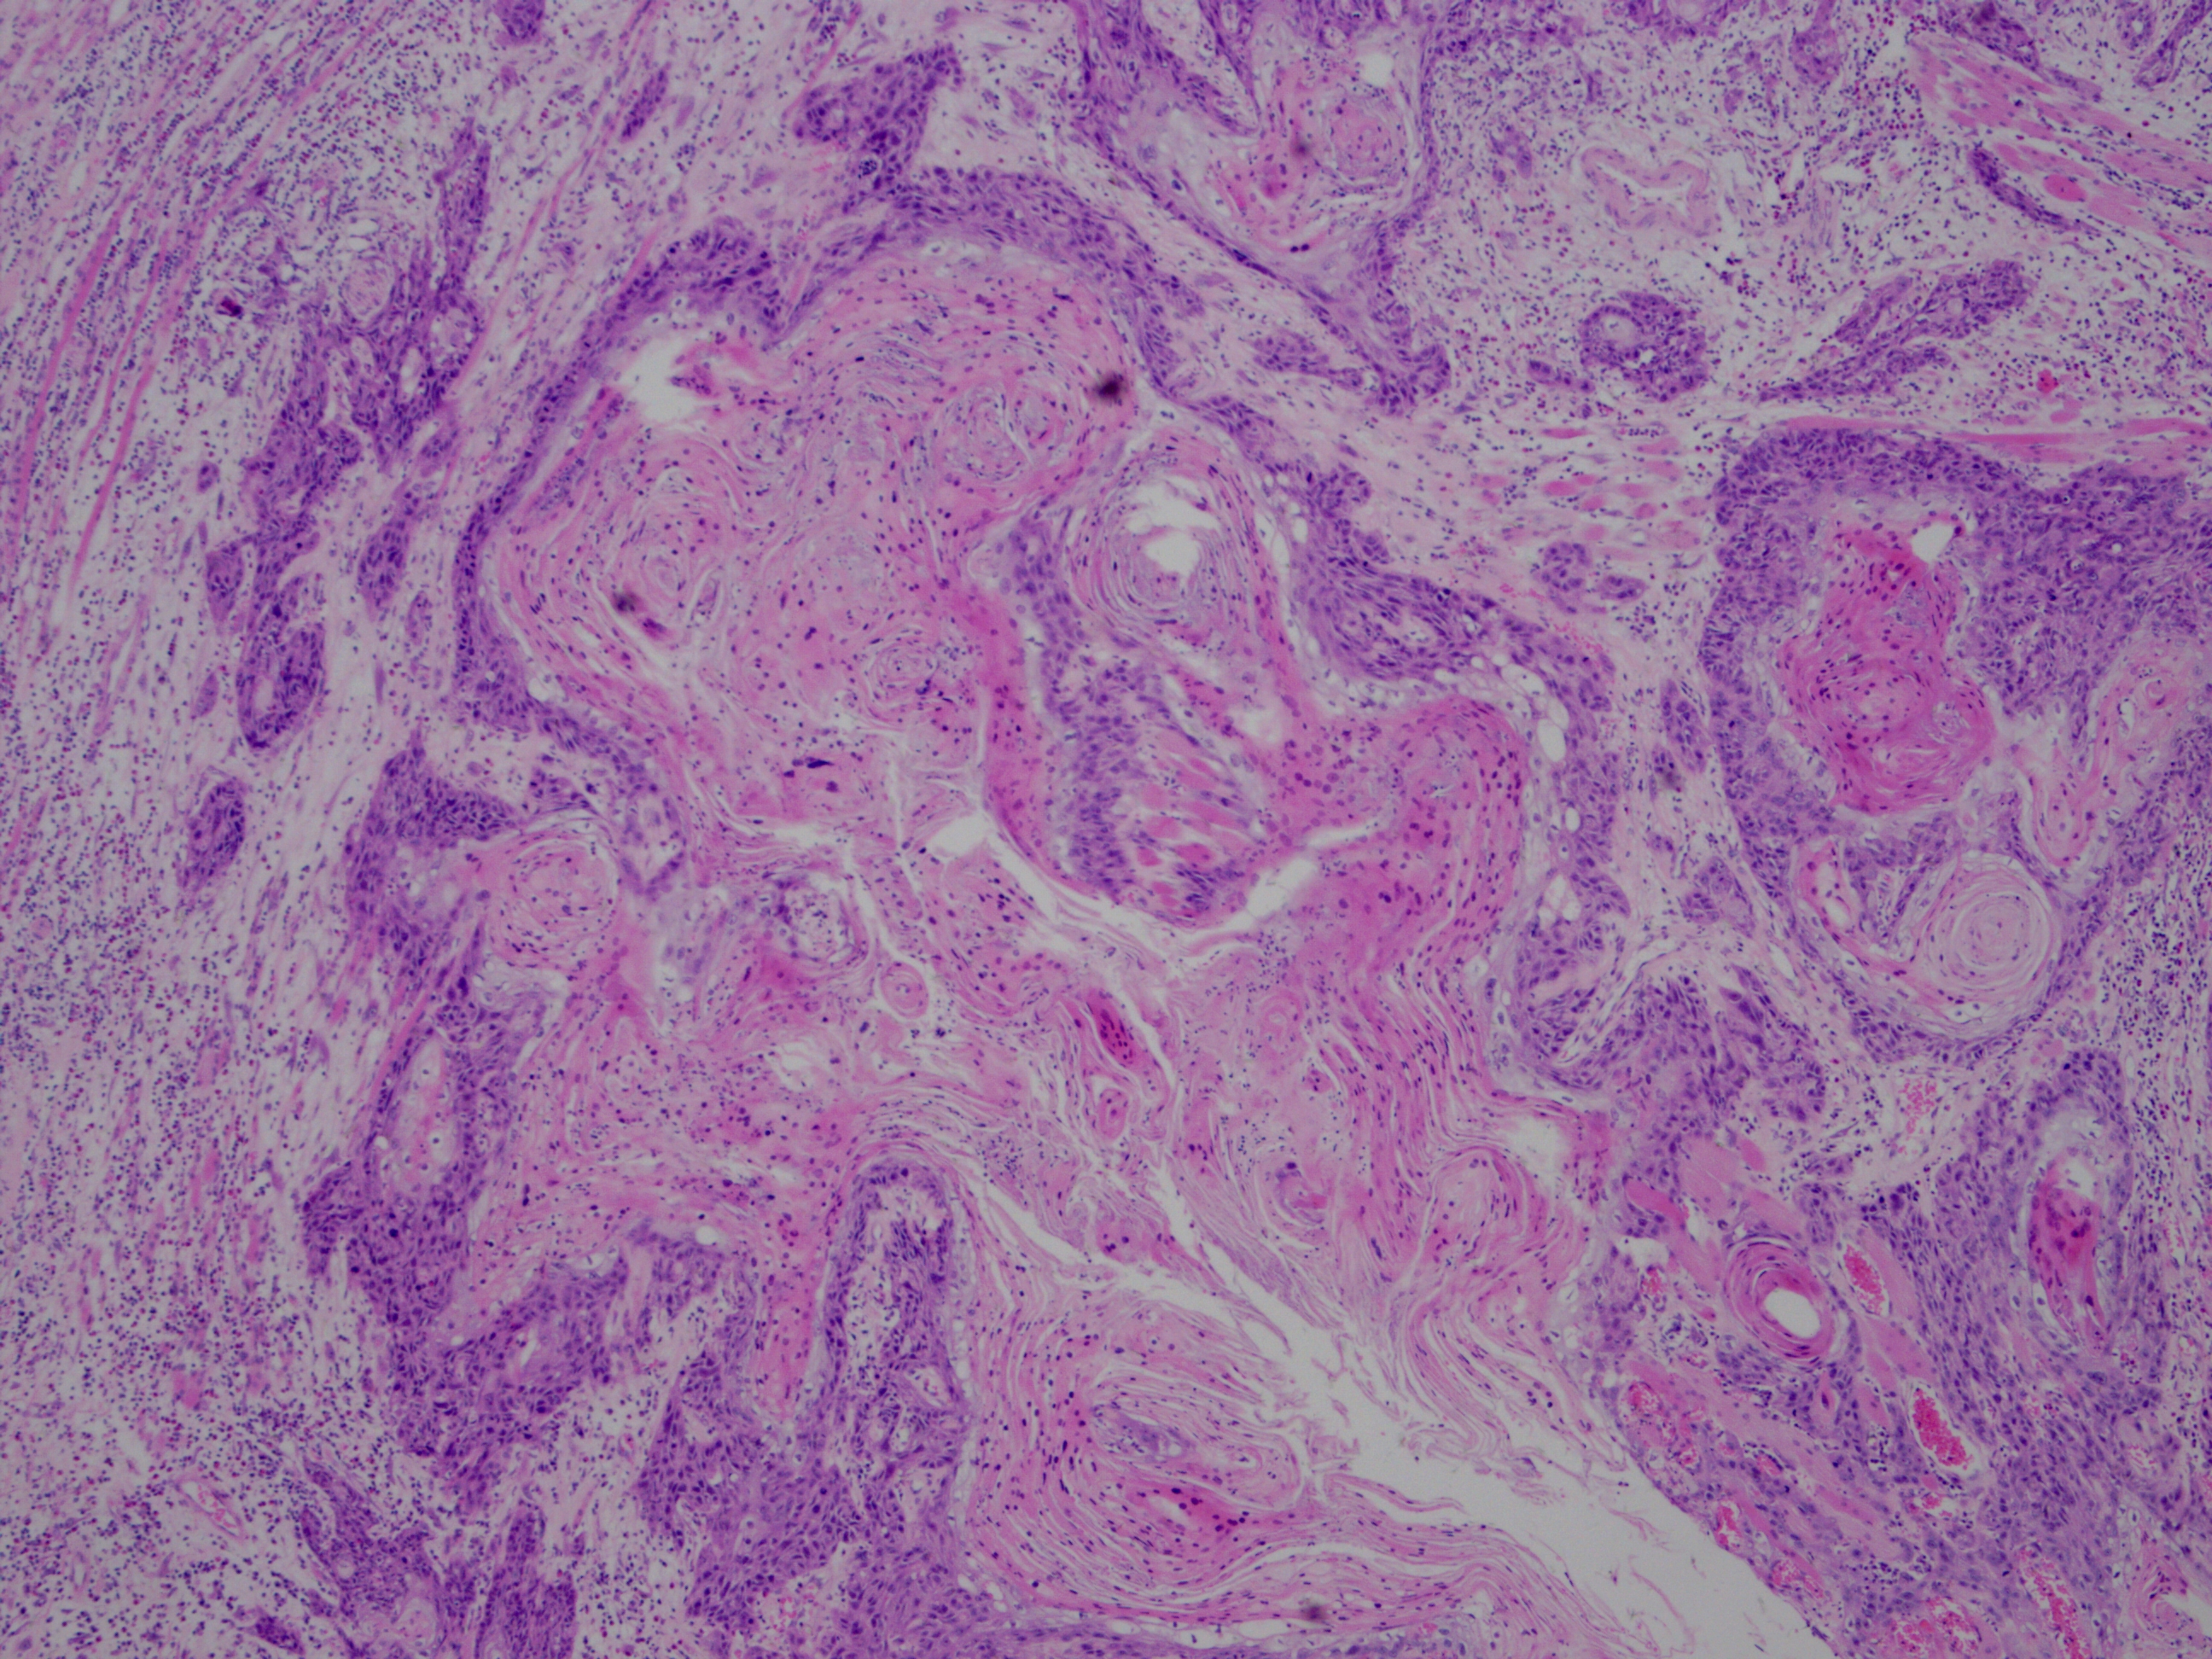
(H&E, original magnification ×40)
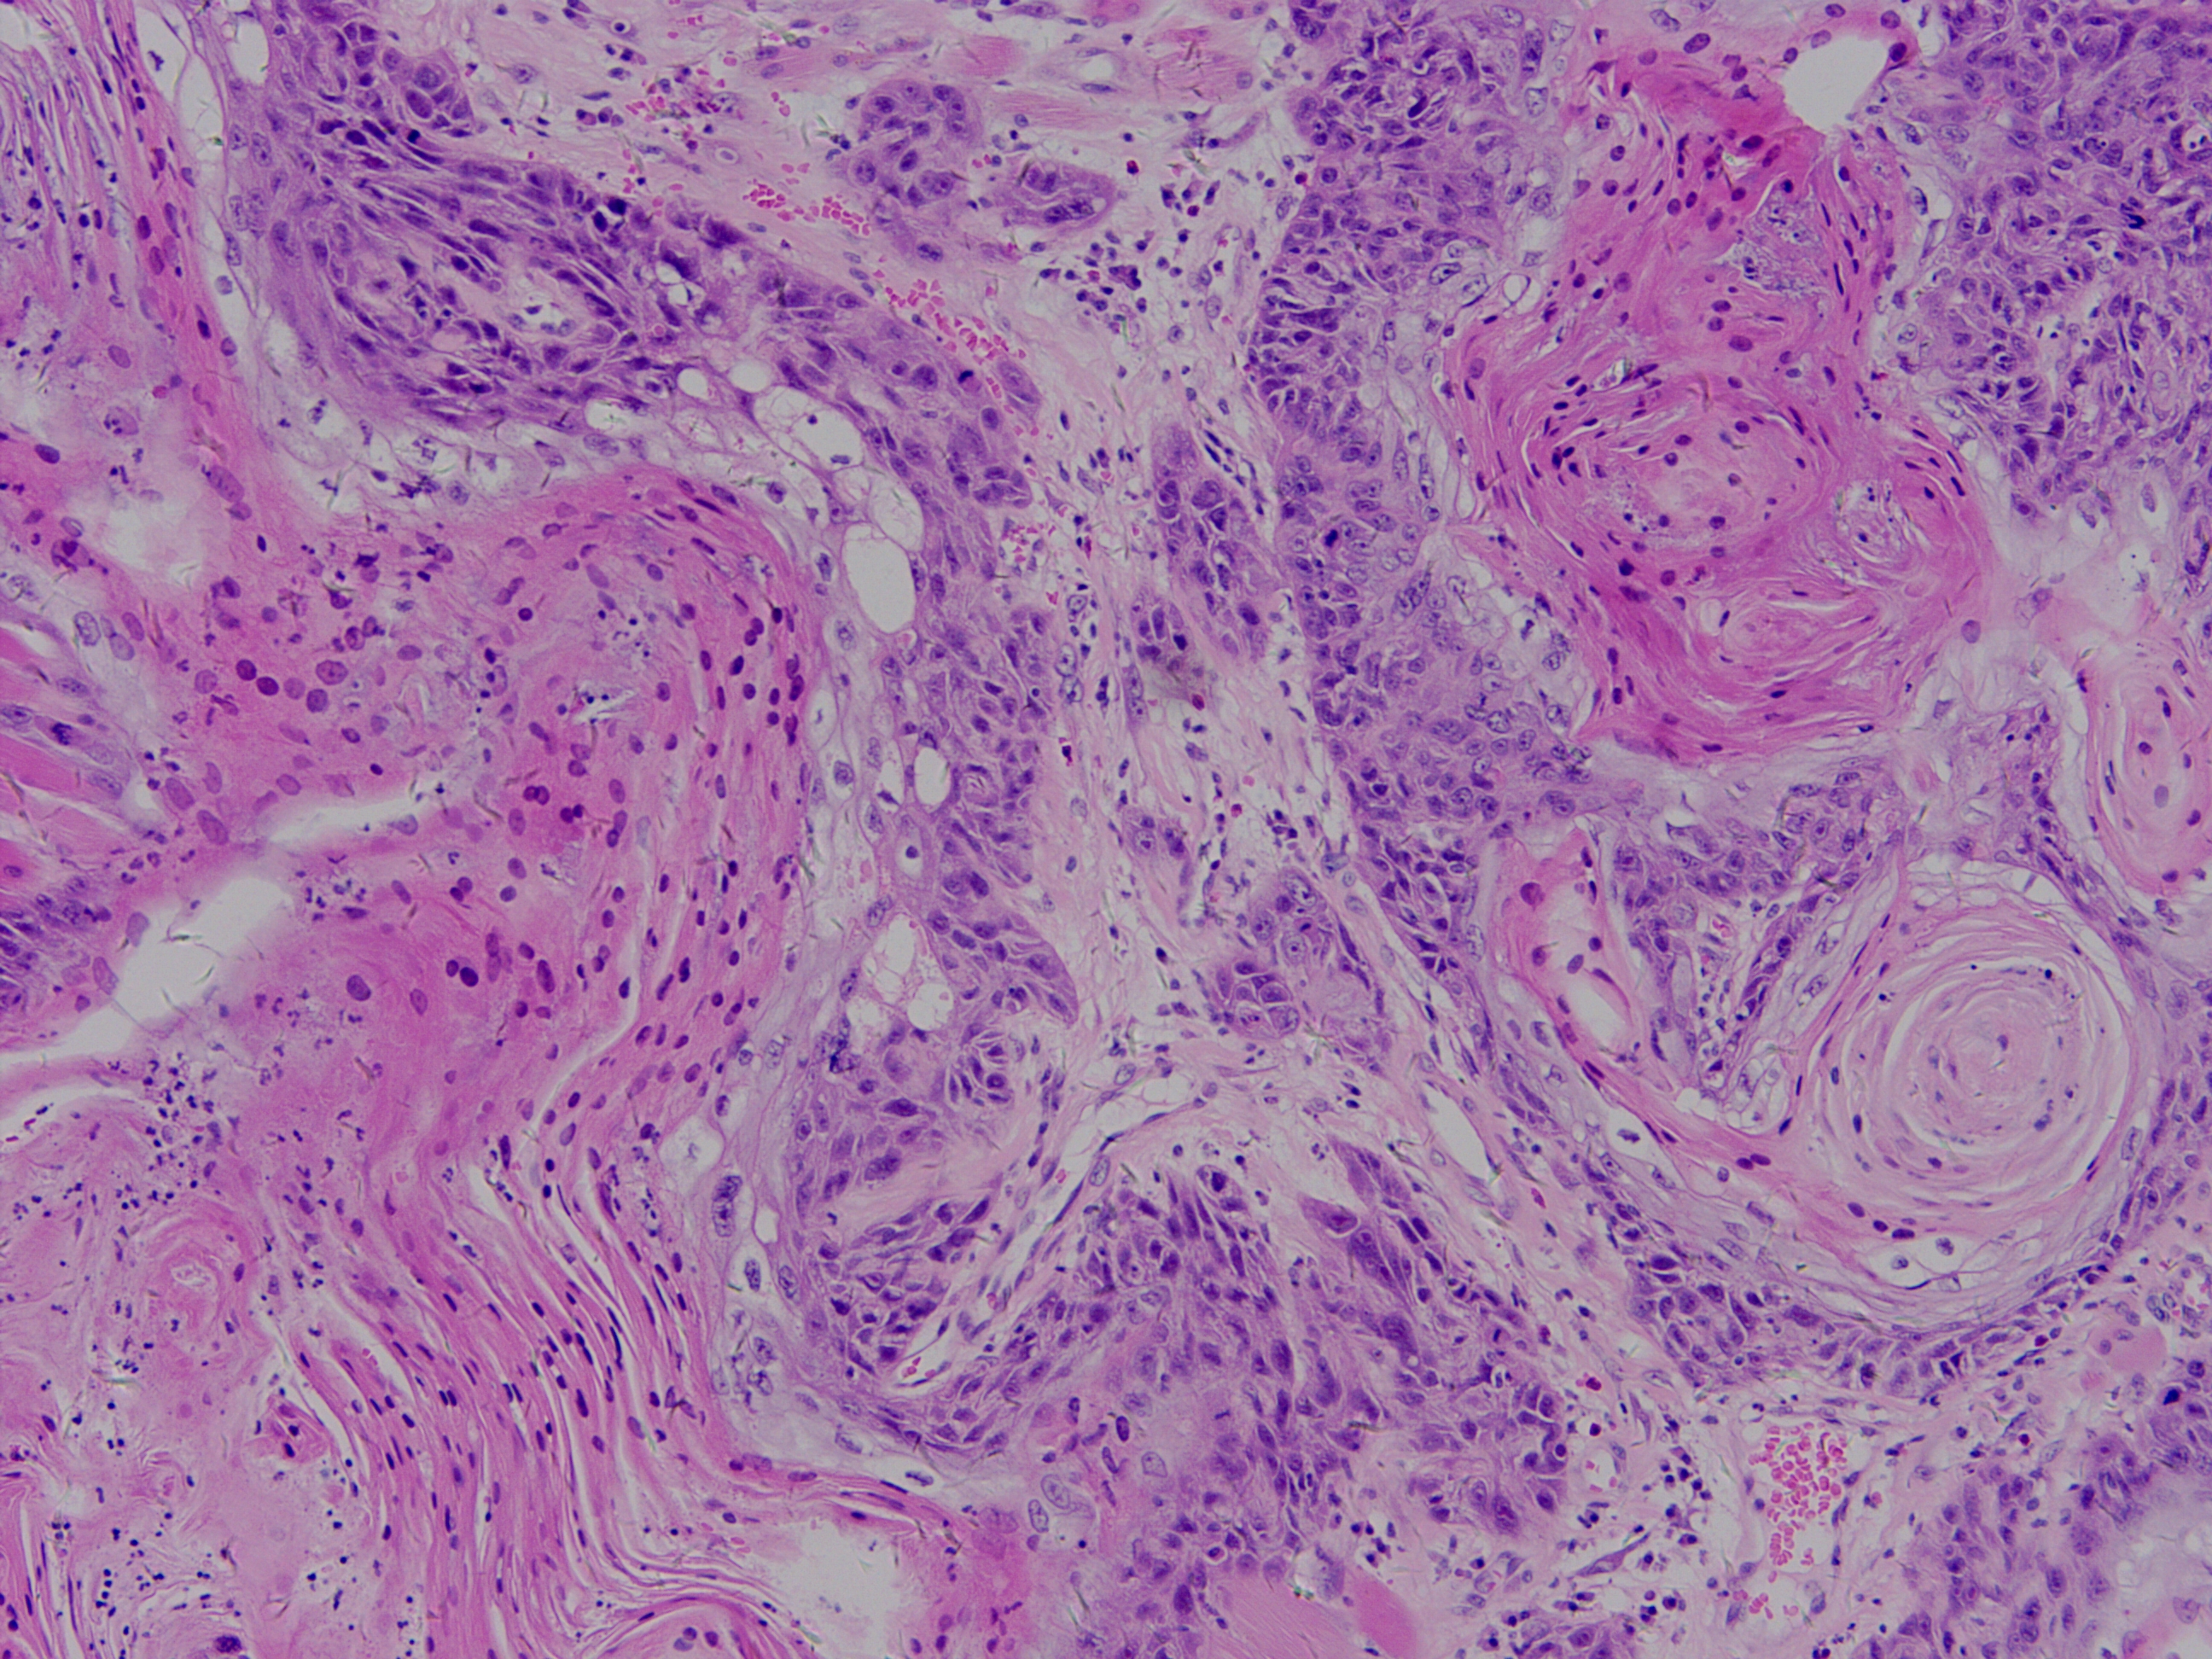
(H&E, original magnification ×100)
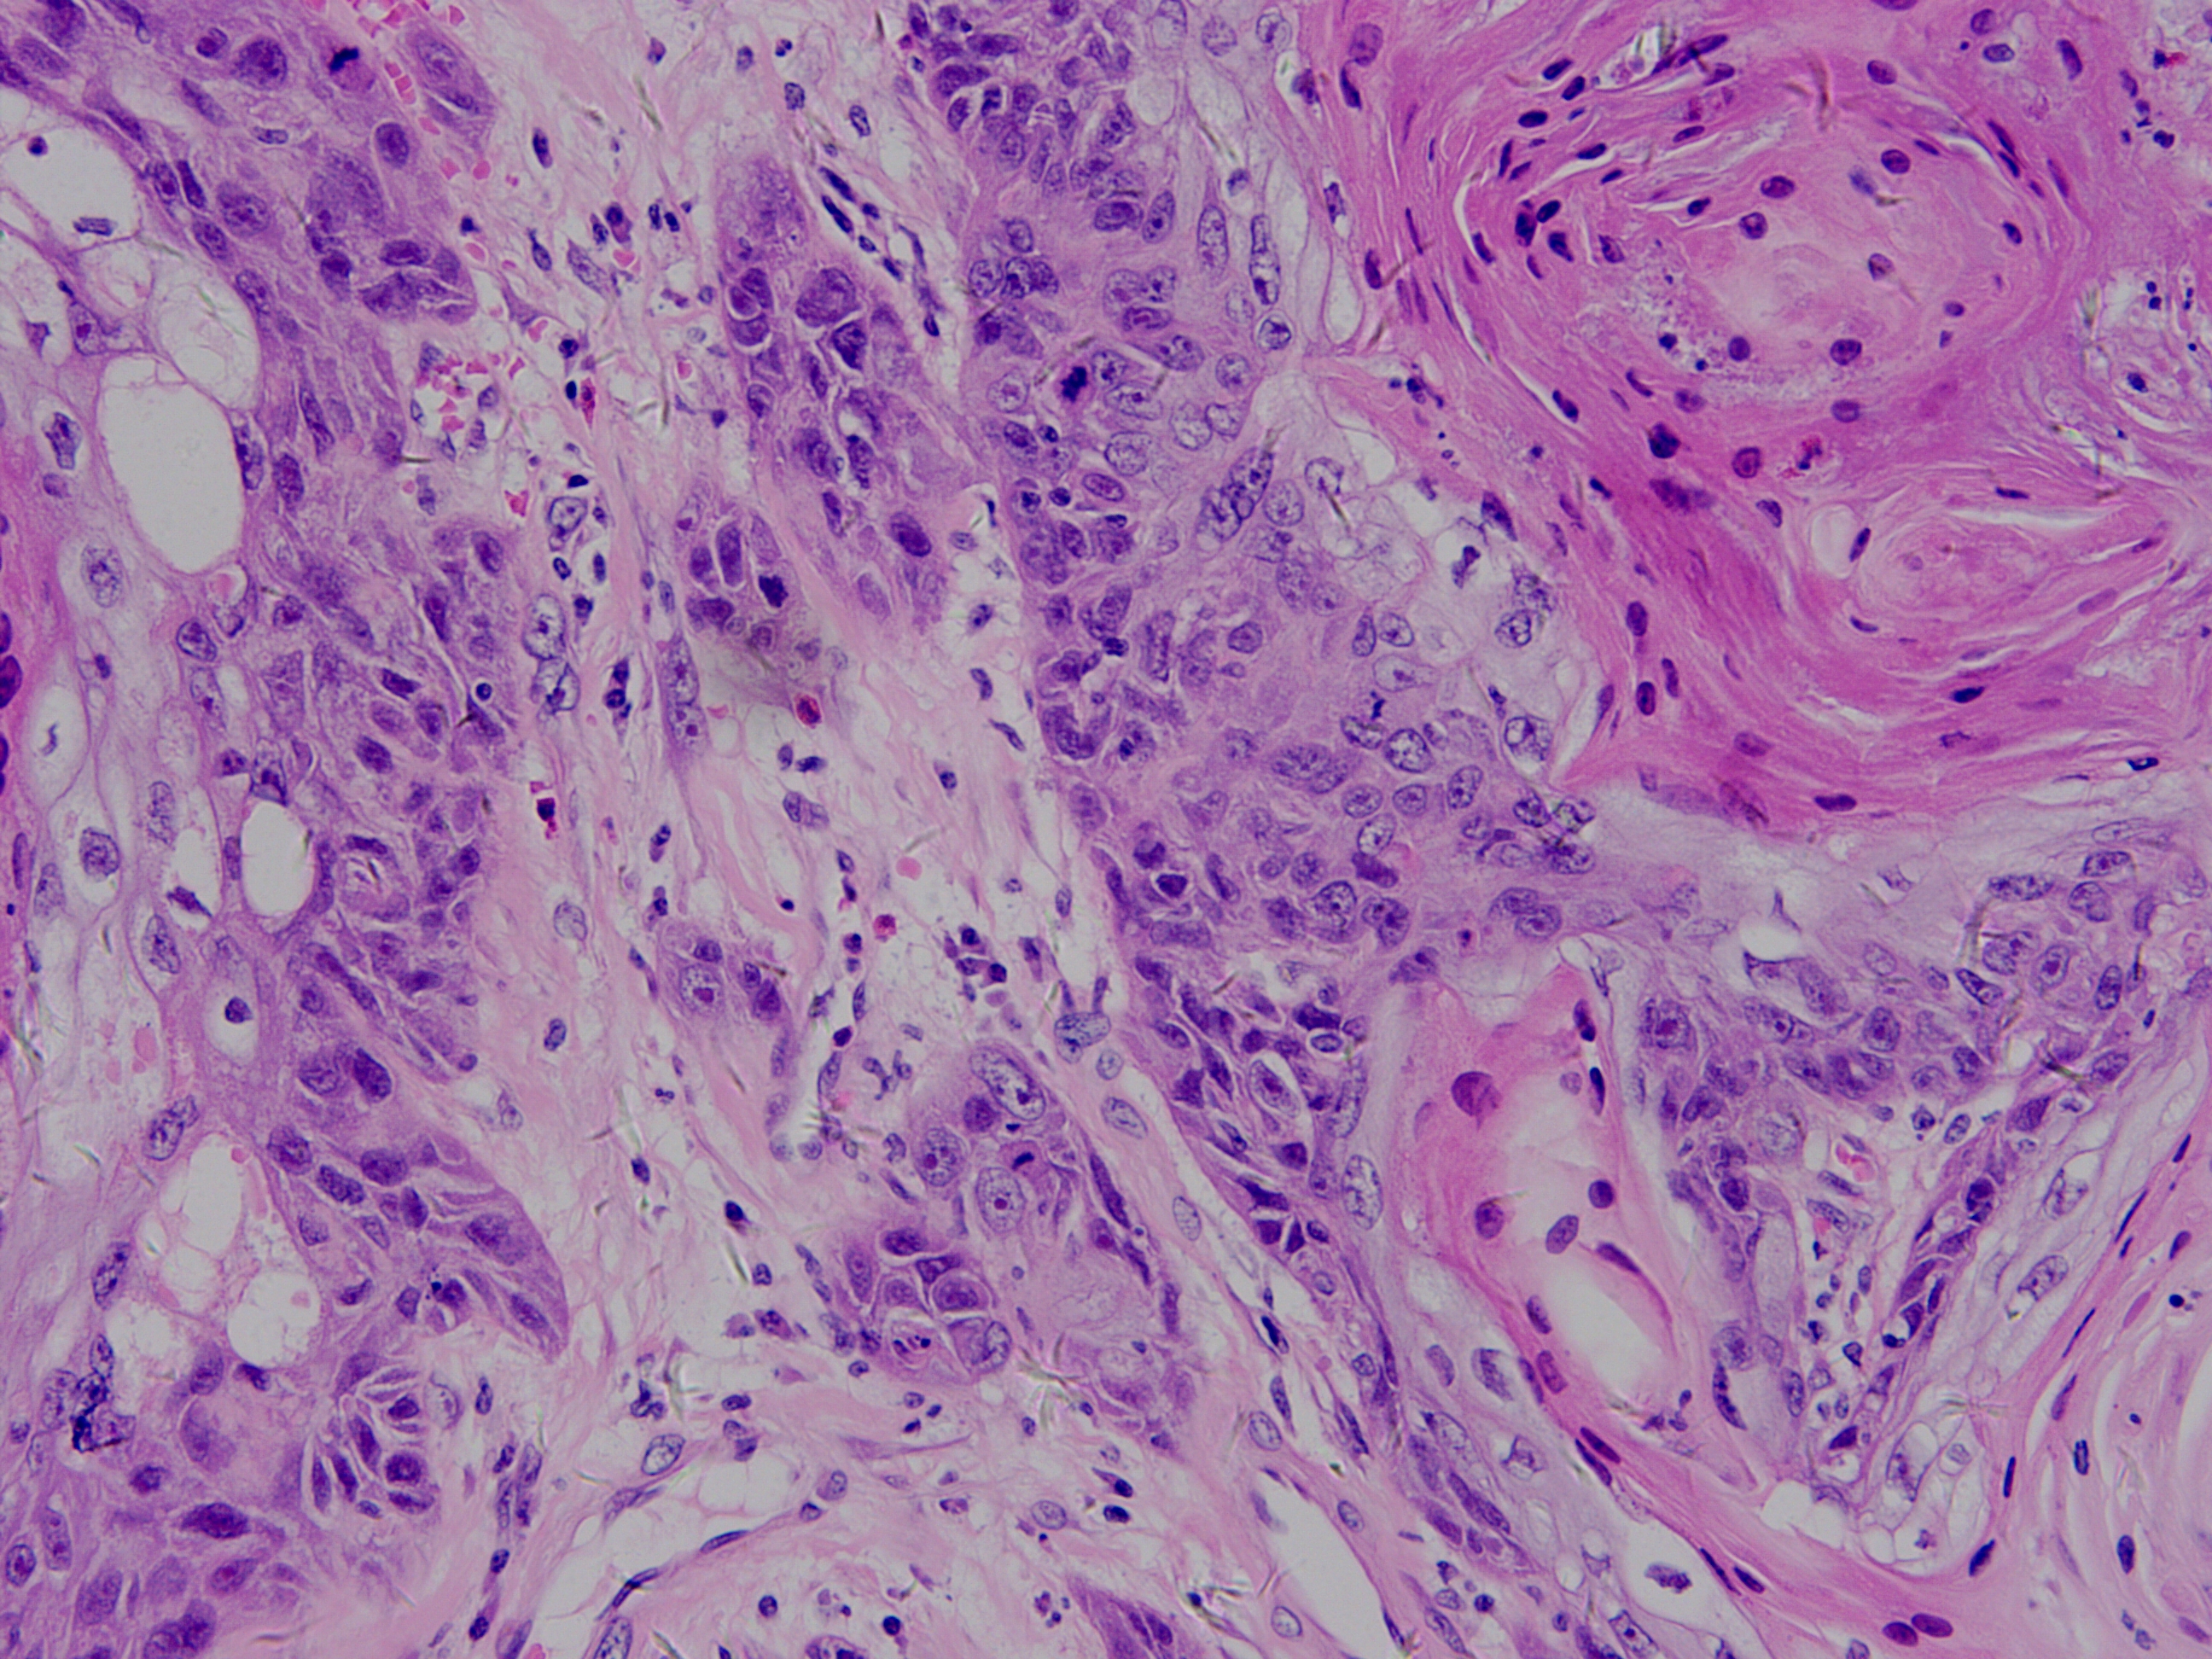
(H&E, original magnification ×200)
Formalin-fixed, paraffin-embedded tissue from the mouth or throat, stained with H&E; three microscope photos from the core of the tumor.
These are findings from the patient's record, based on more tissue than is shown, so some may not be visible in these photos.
The tumor was diagnosed as squamous cell carcinoma, well differentiated. There is no record of perineural invasion, vascular invasion or lymph node metastasis. The surgical margin was negative.